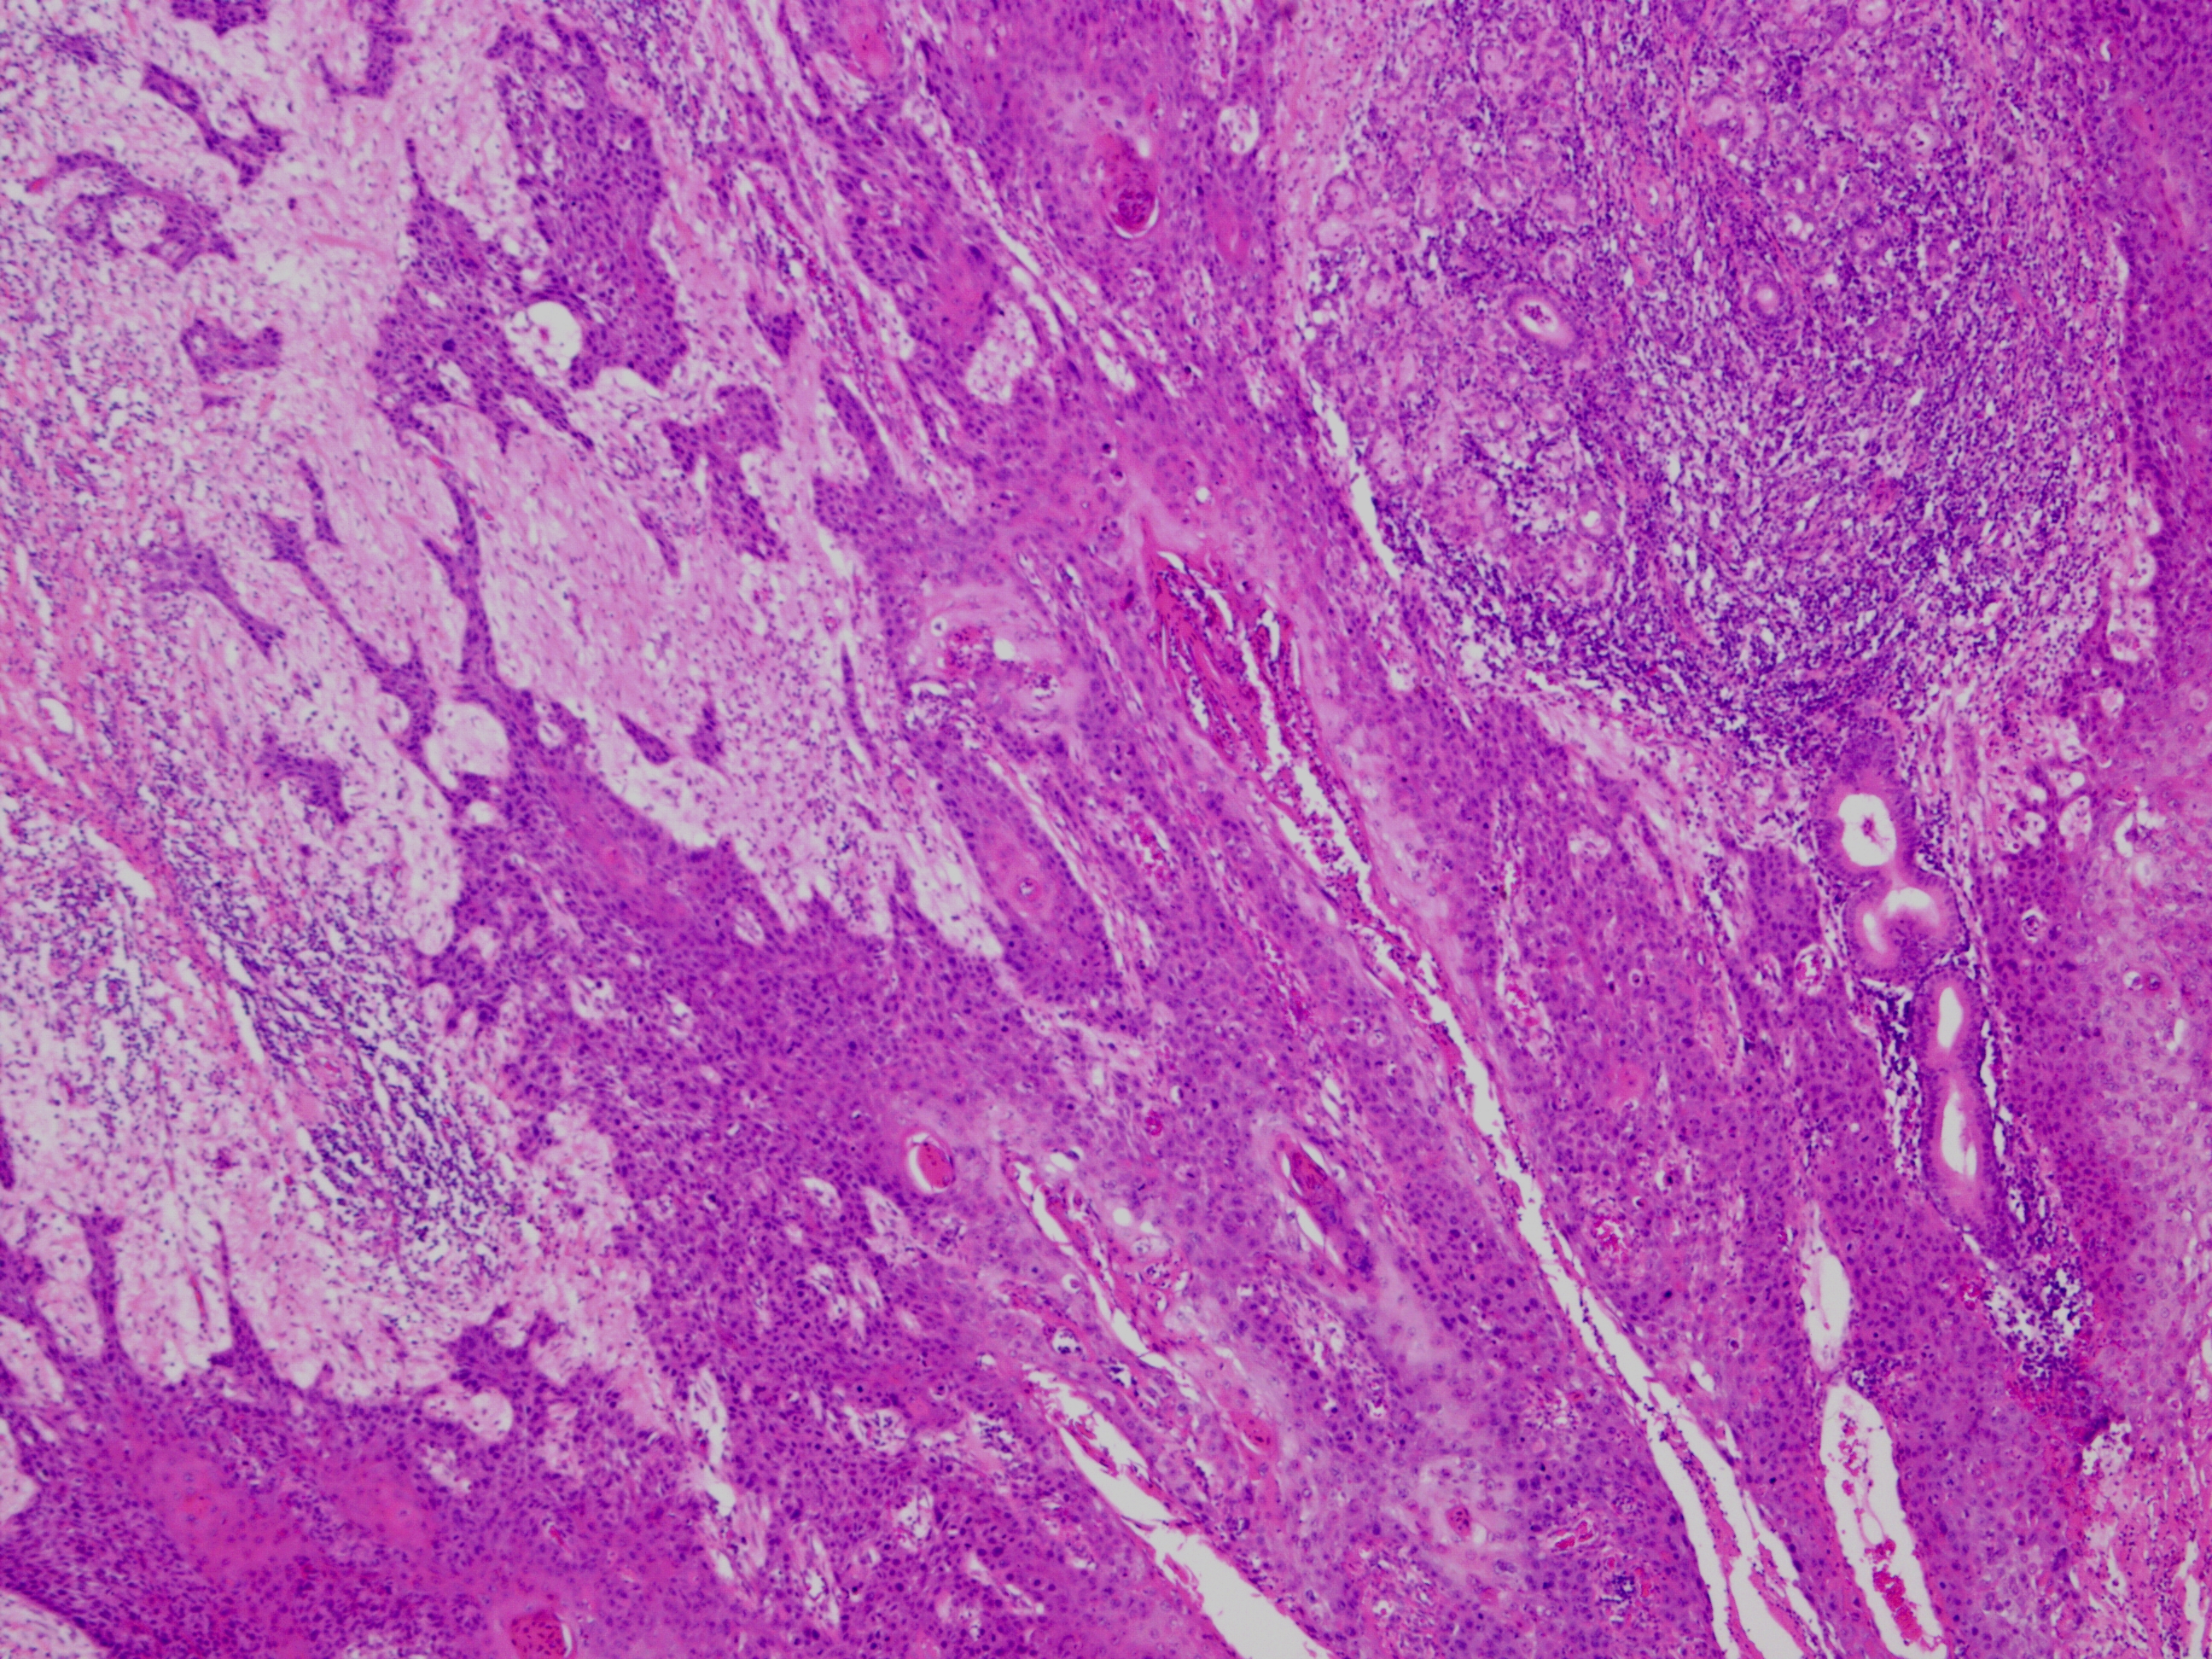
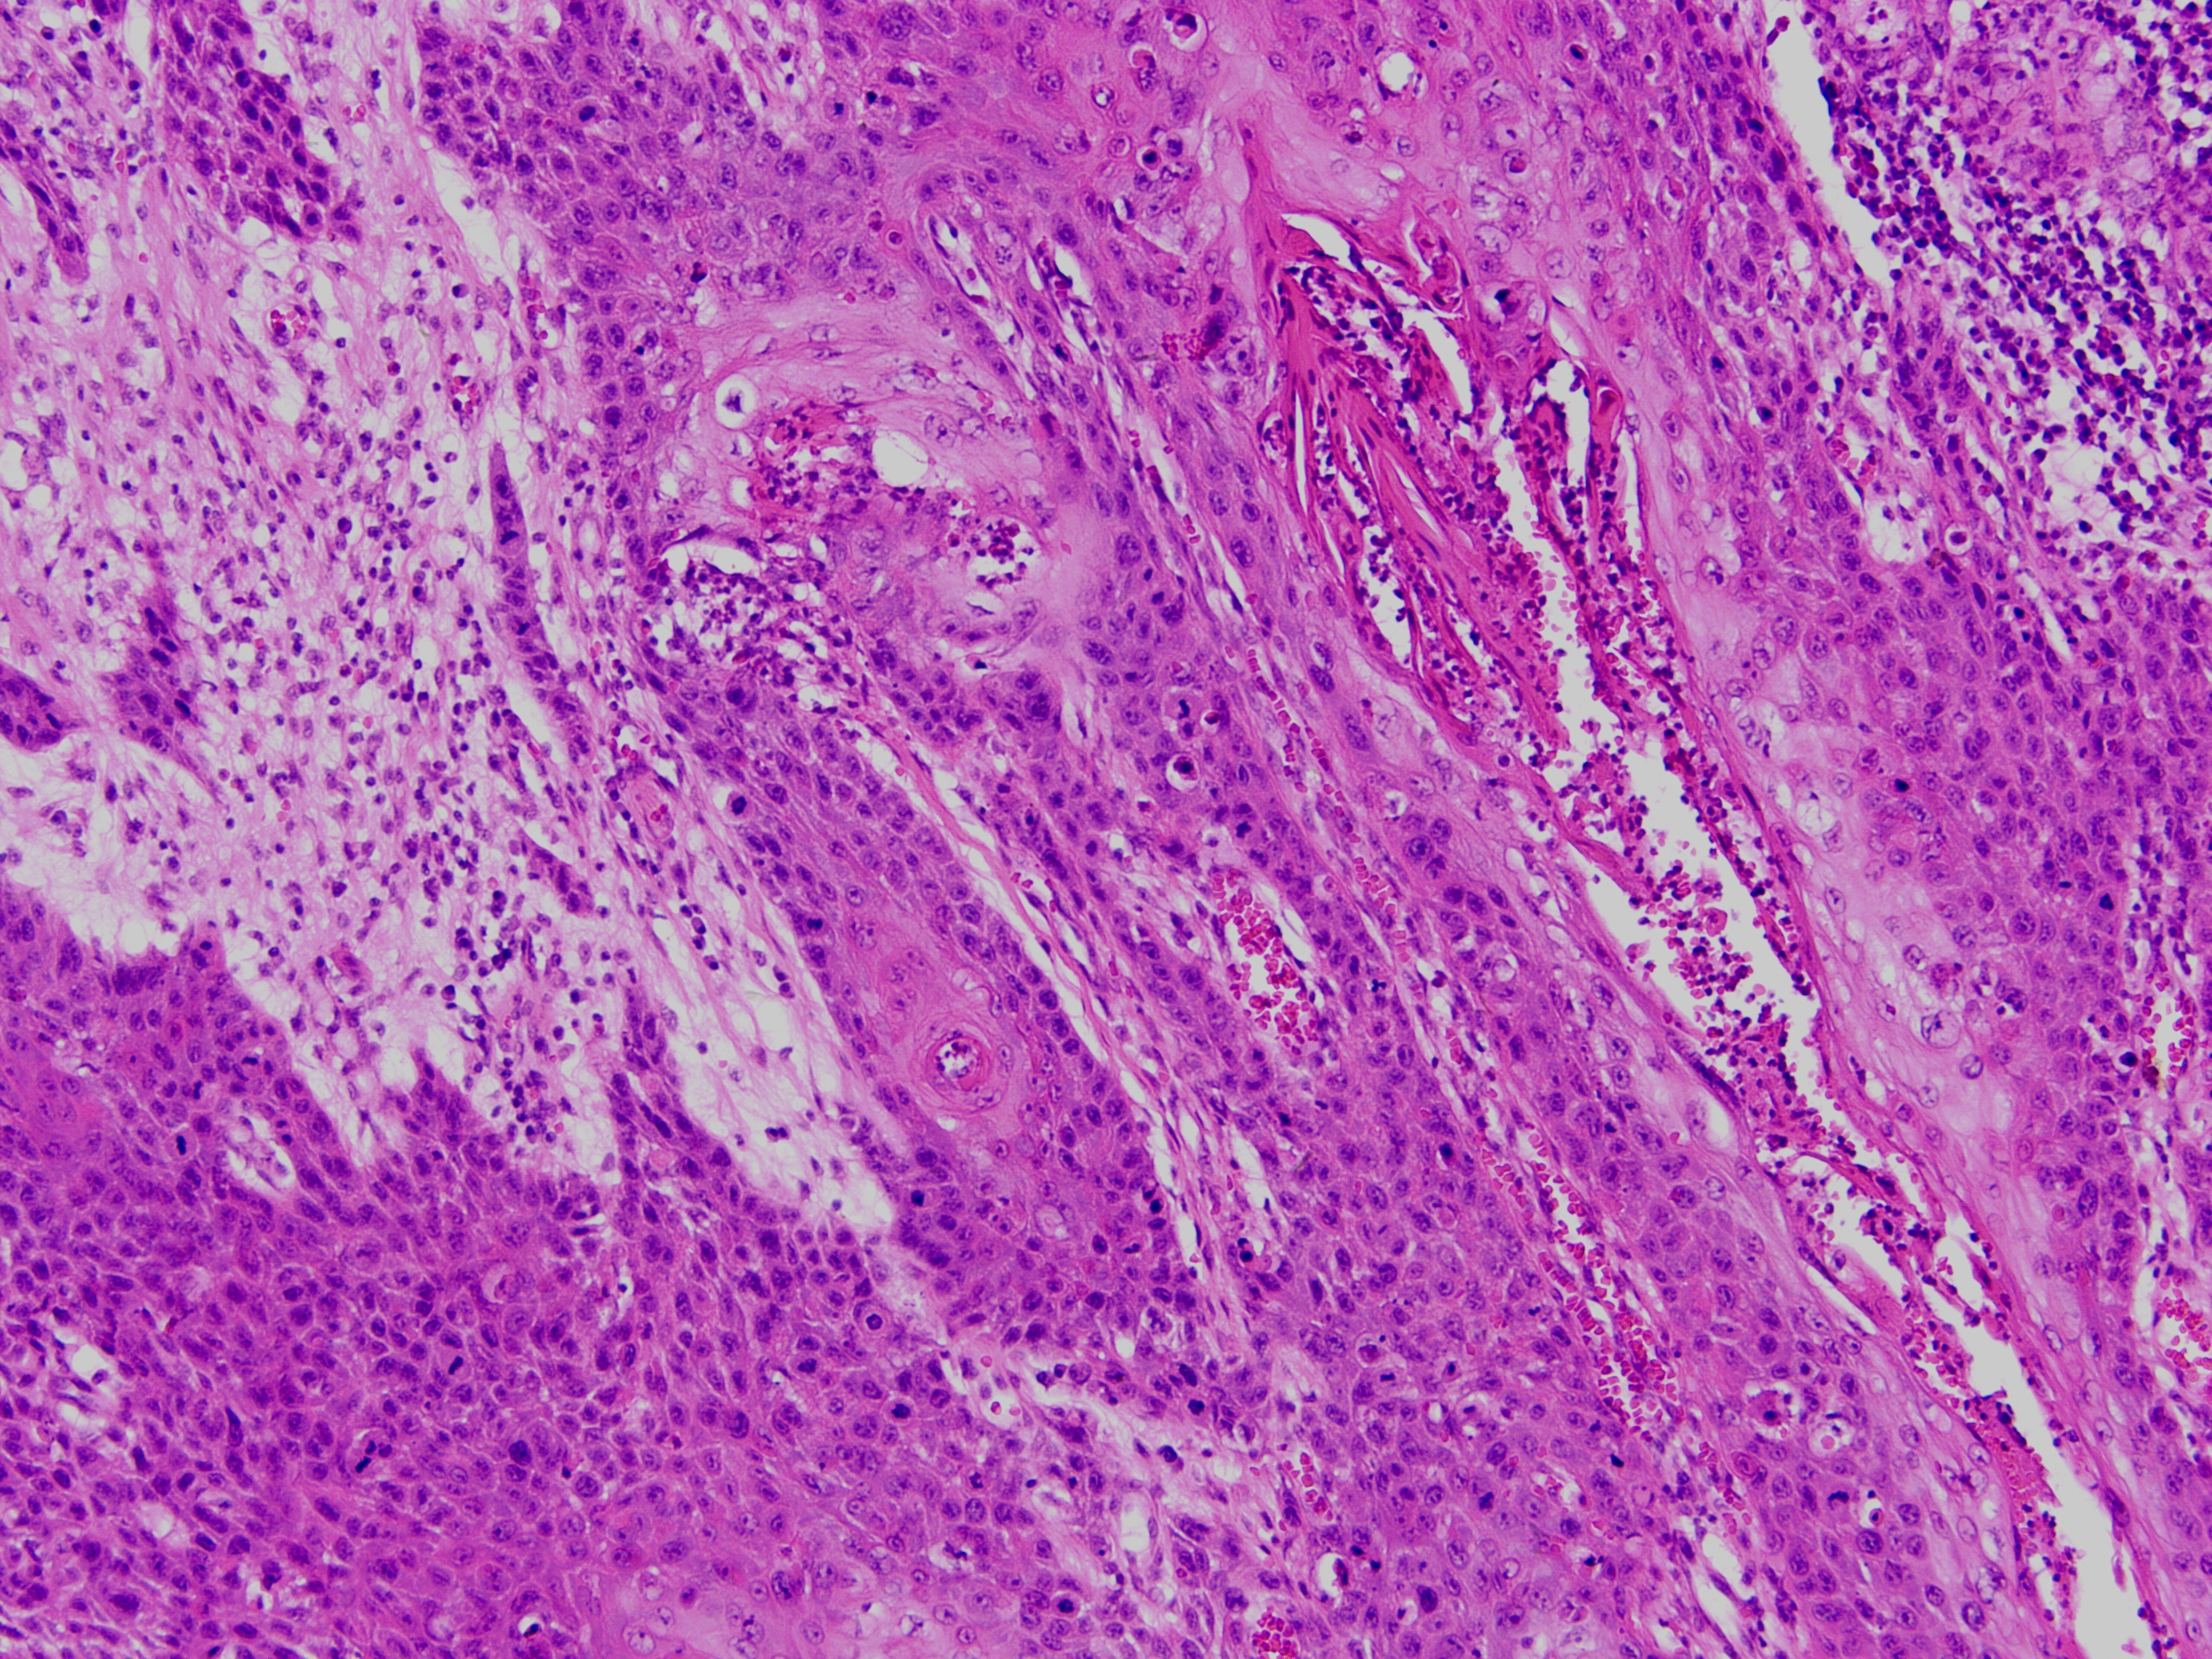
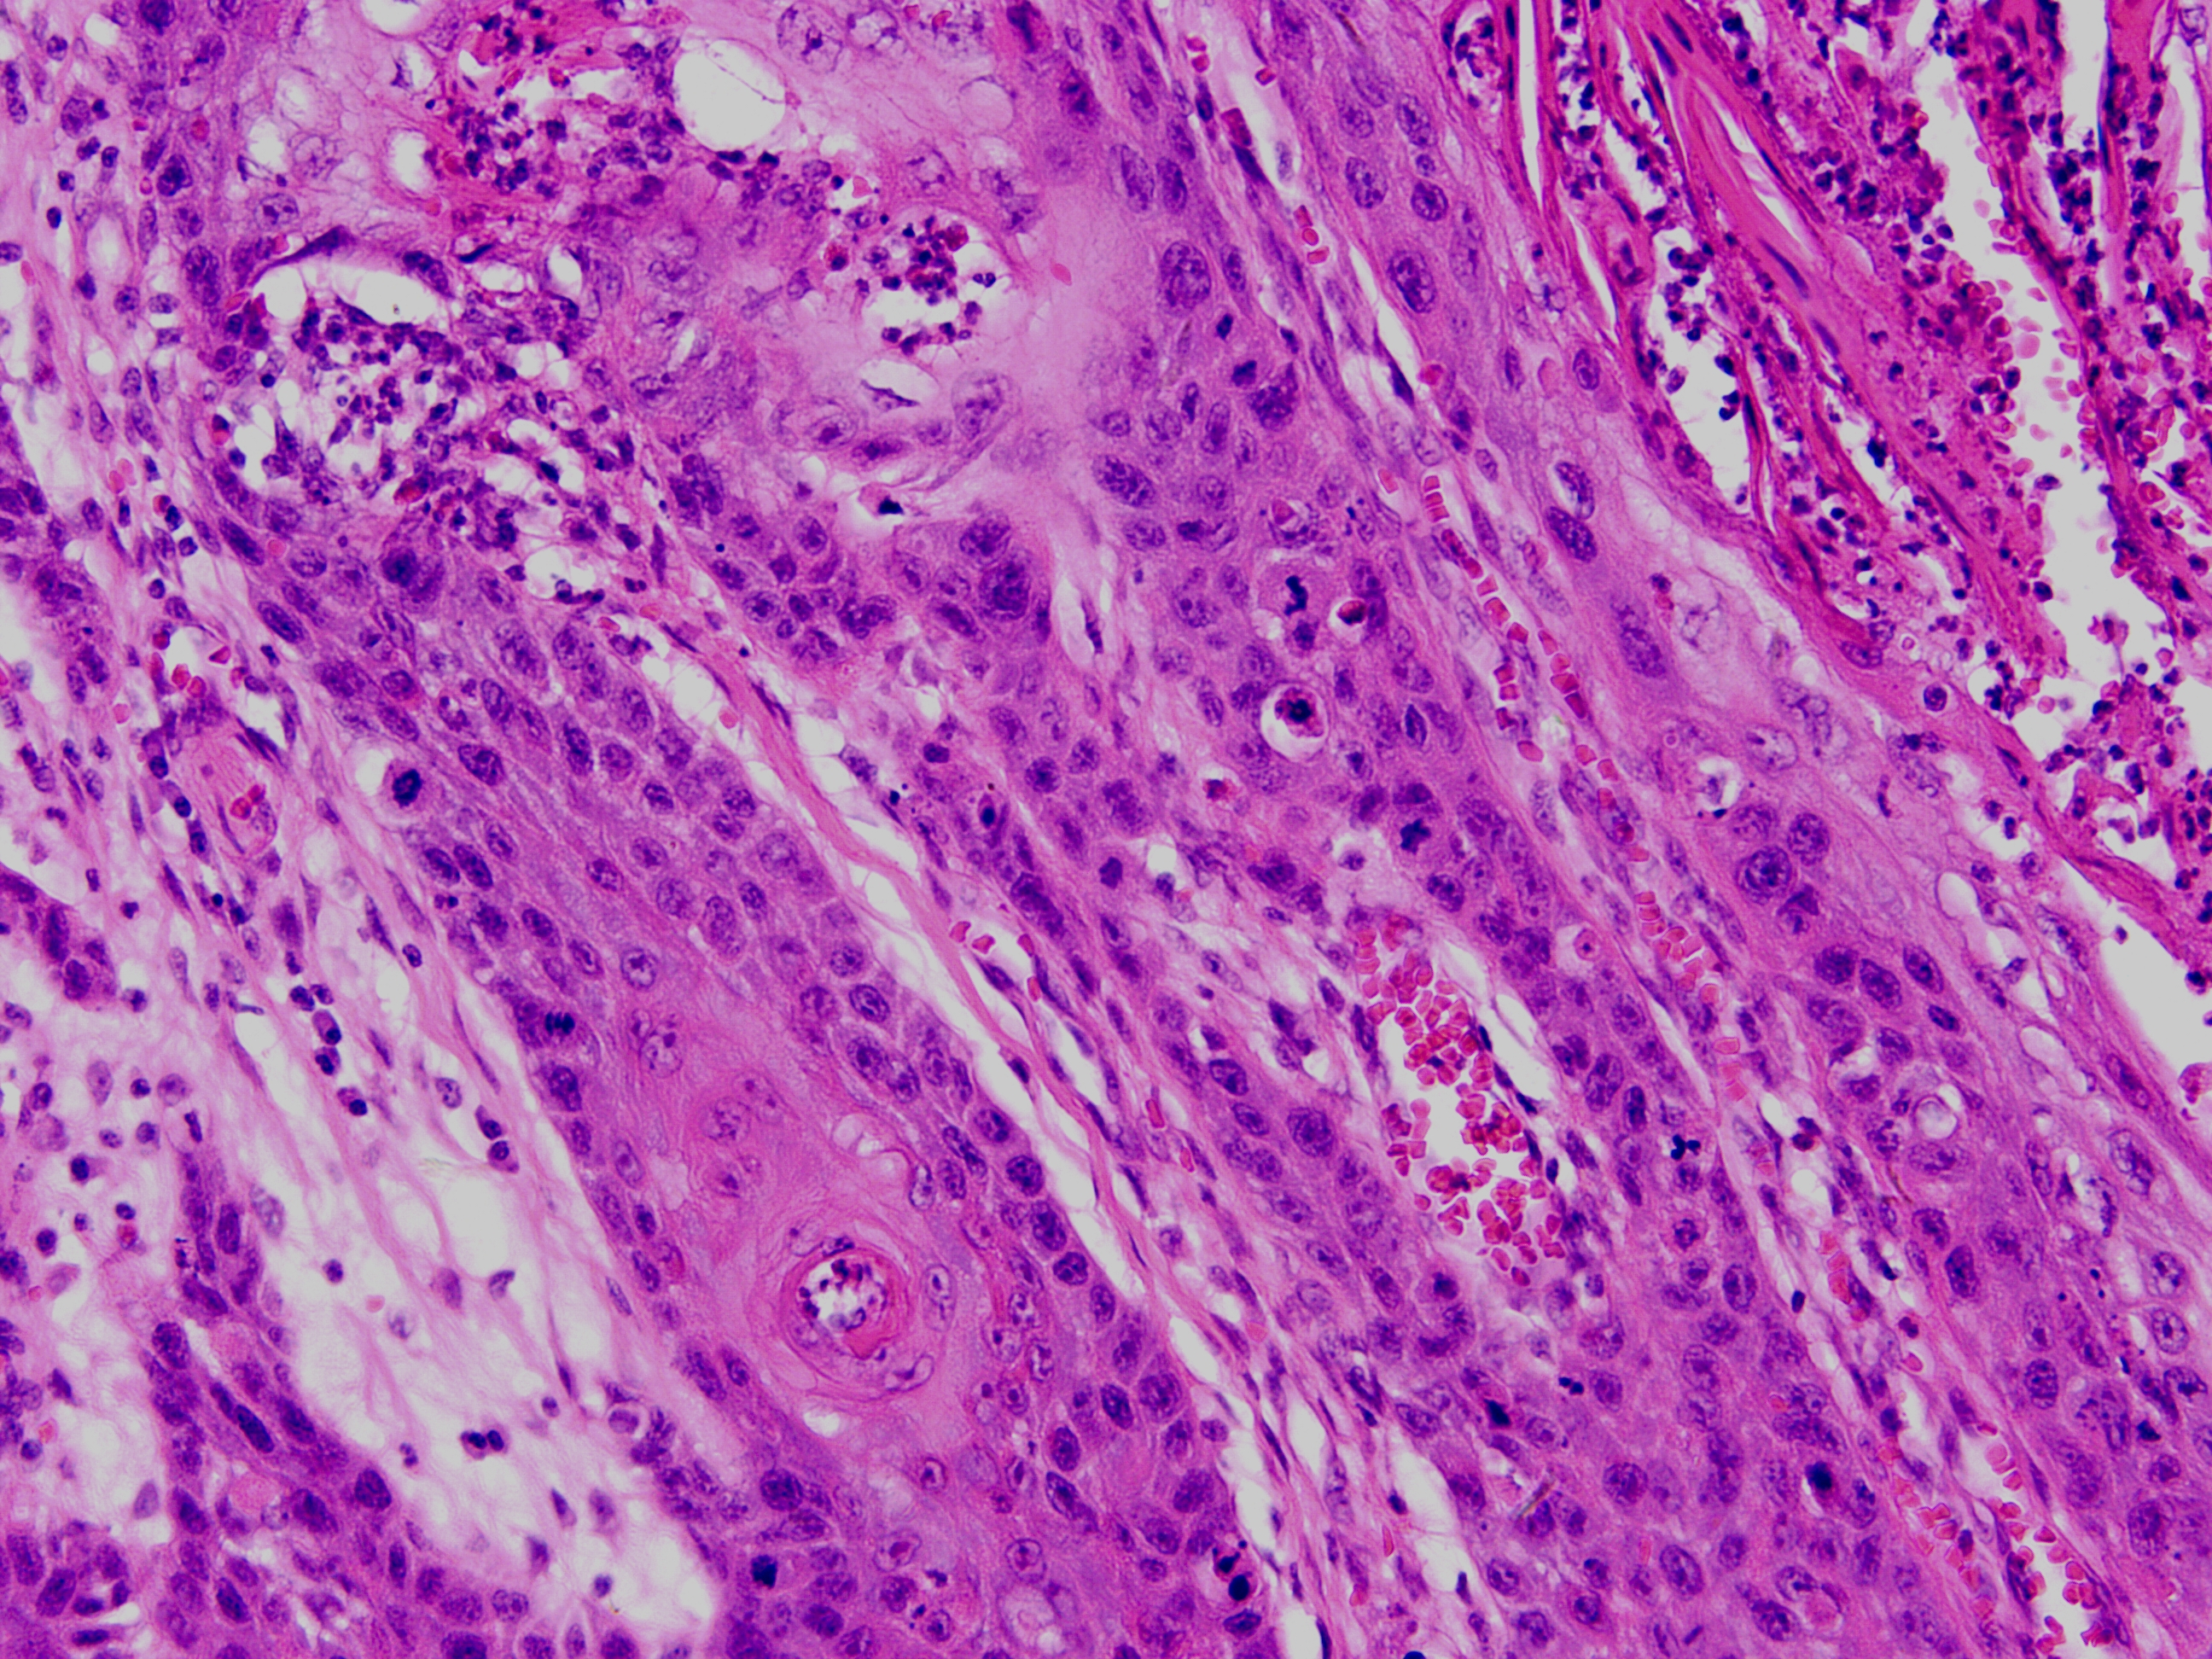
Formalin-fixed, paraffin-embedded tissue from the gingiva or jaw, stained with H&E; three views of one area from the tumor core with objectives of 4×, 10× and 20×, in that order.
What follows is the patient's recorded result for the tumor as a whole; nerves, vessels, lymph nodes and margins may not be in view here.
Diagnosis: oral squamous cell carcinoma
Tumor differentiation: moderately differentiated
Perineural invasion (PNI): not recorded
Intravascular tumor emboli: not recorded
Regional lymph node metastasis: not recorded
Resection margin: negative